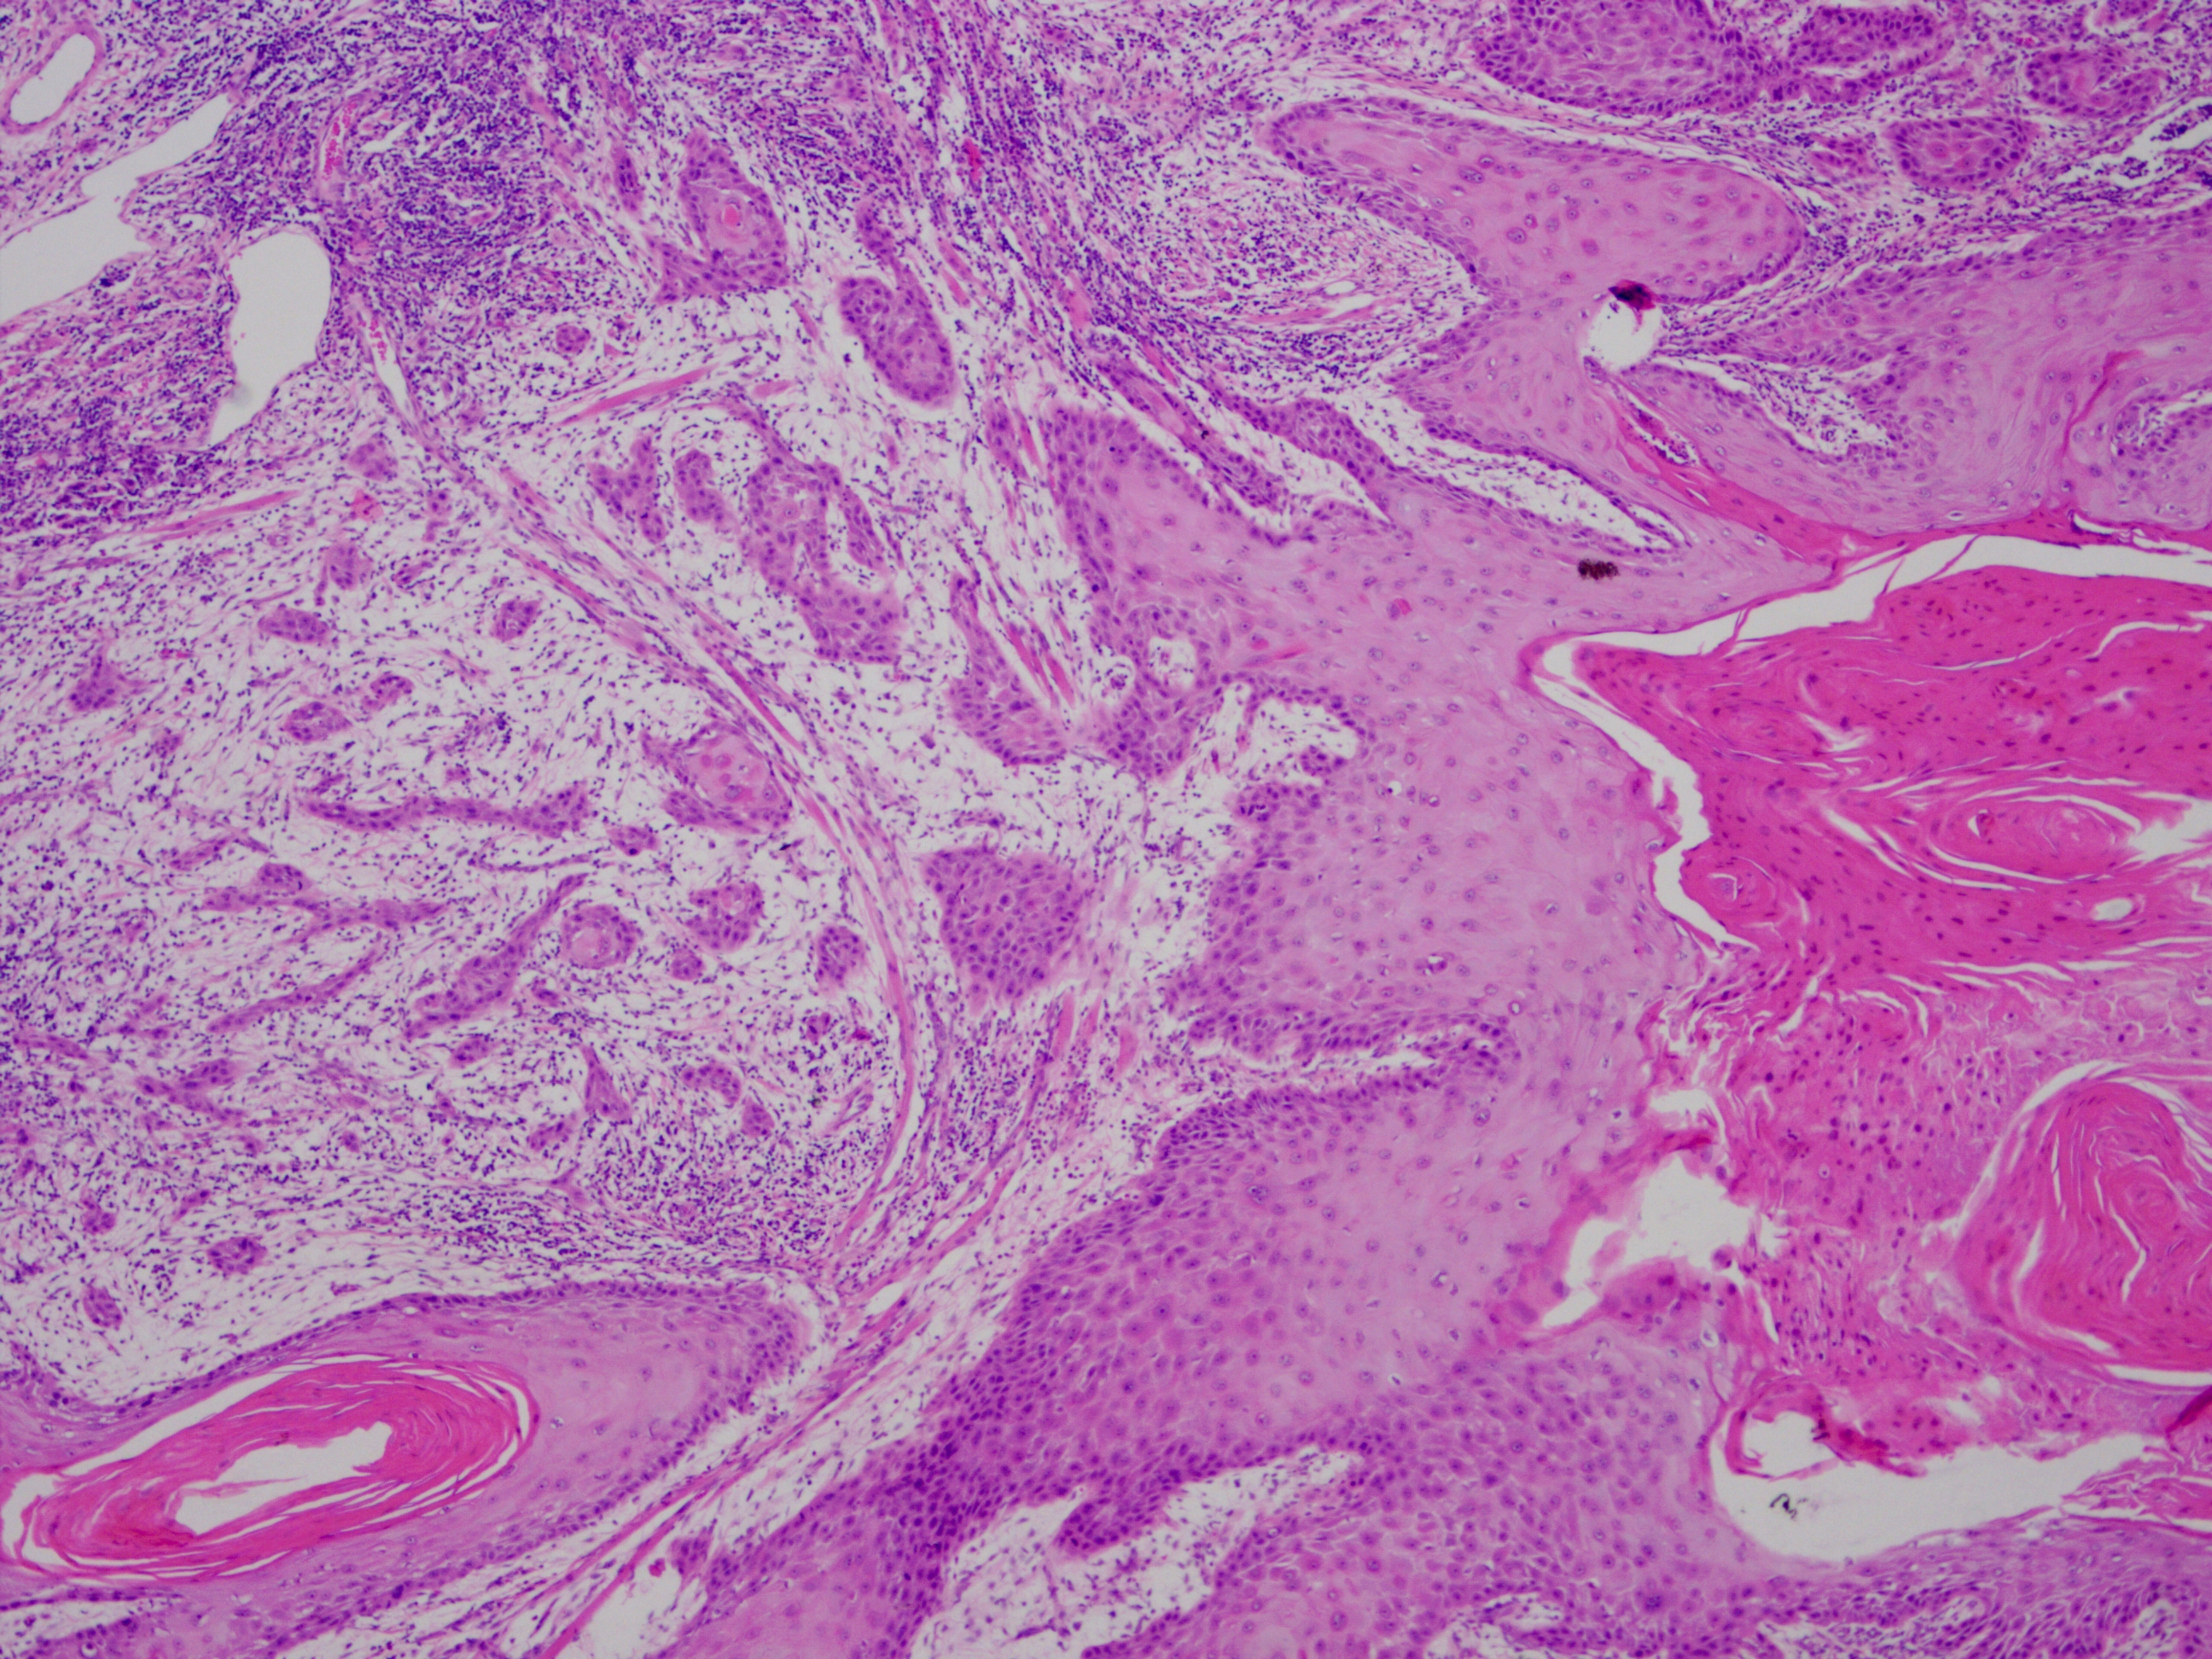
(H&E, 4× objective)
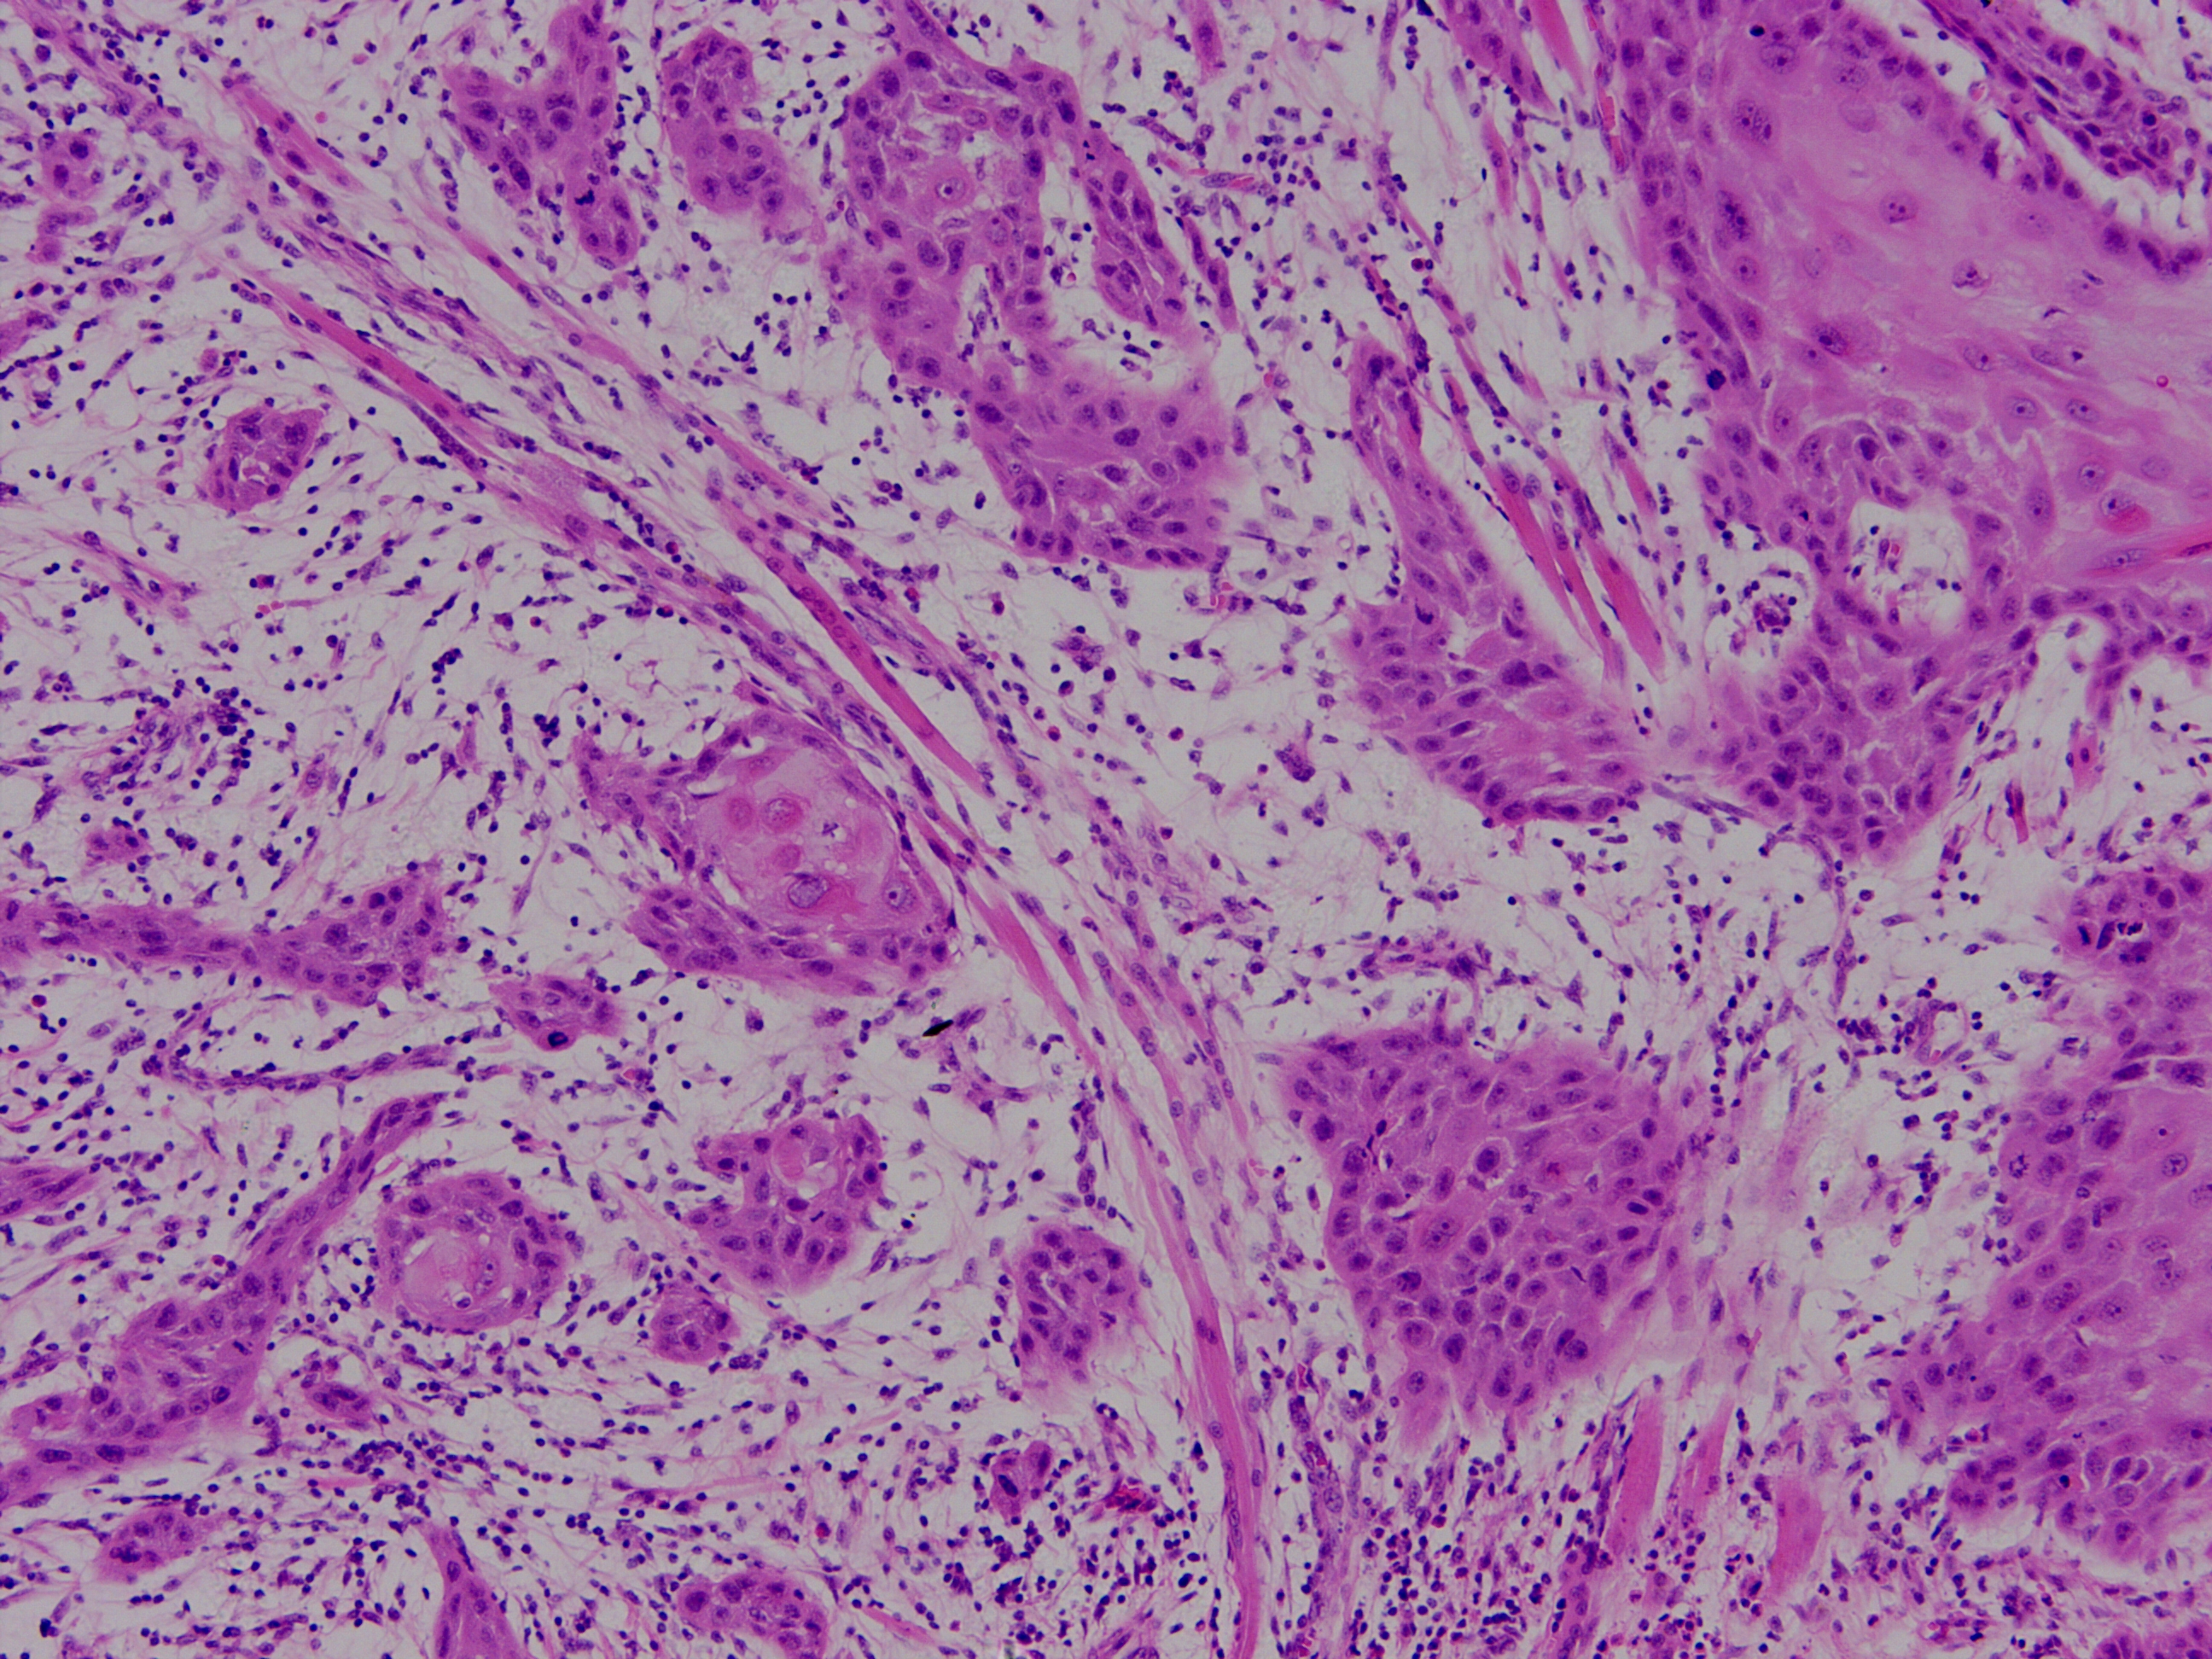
(H&E, 10× objective)
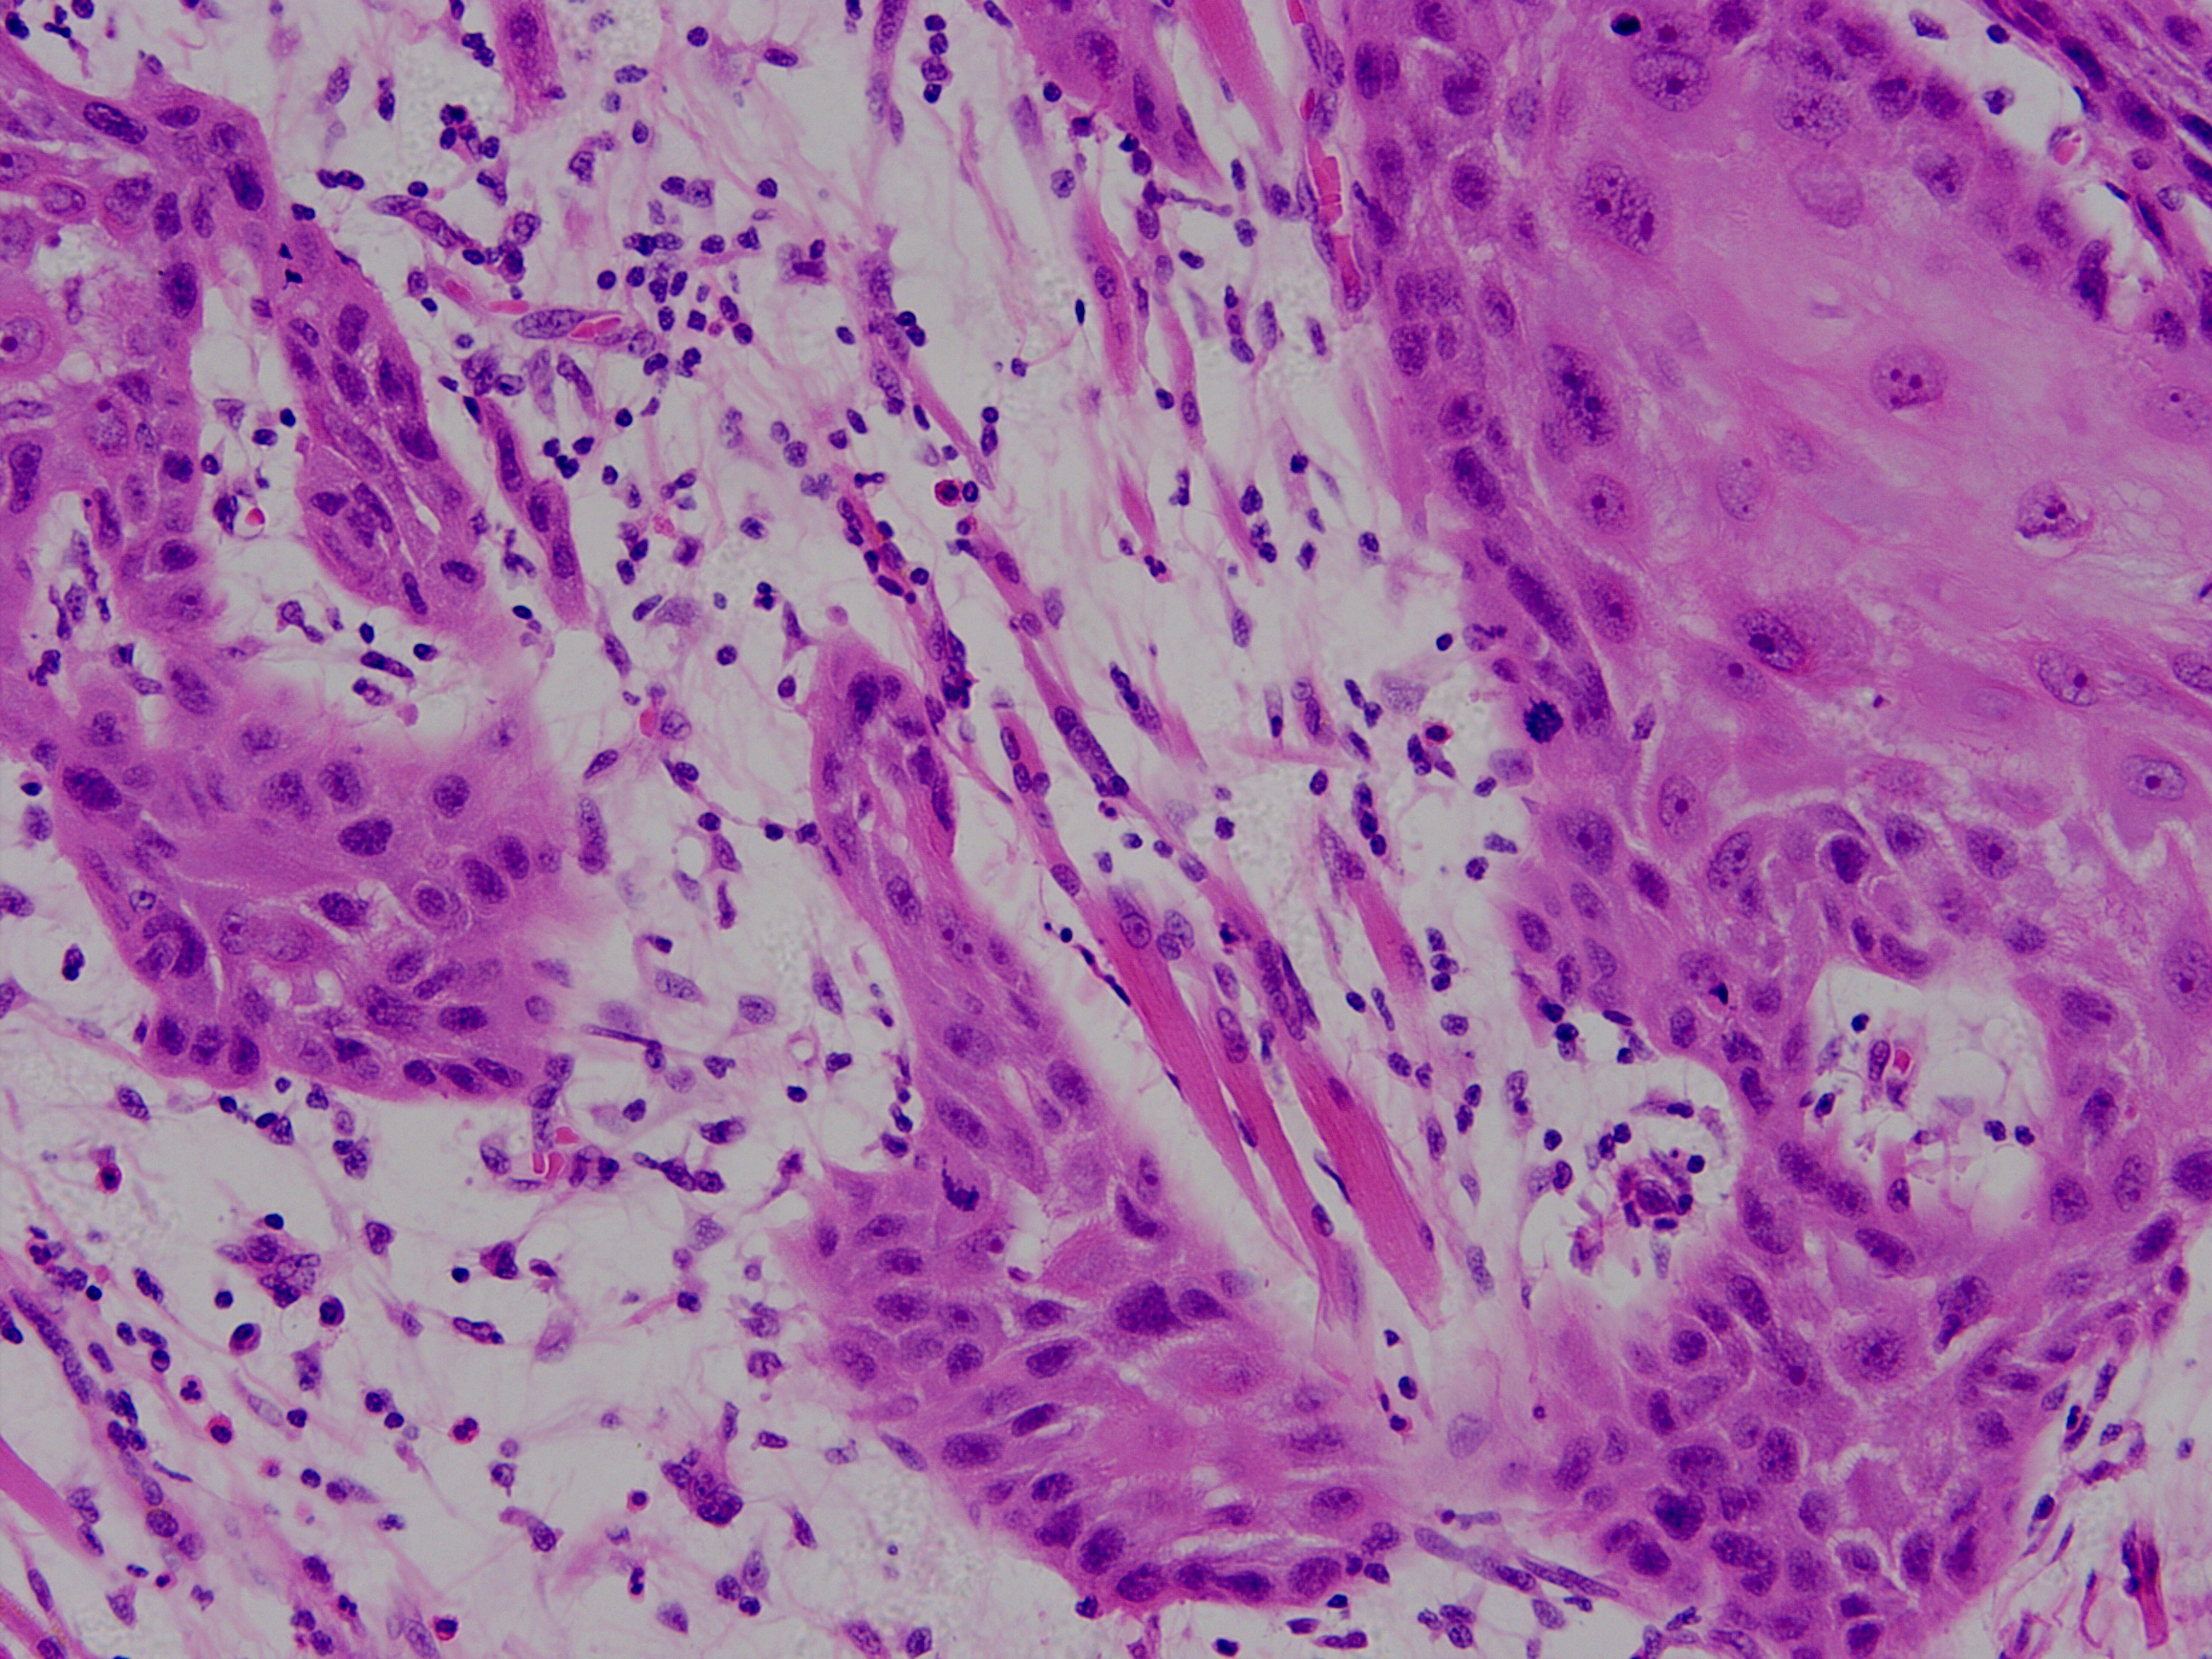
(H&E, 20× objective)
Formalin-fixed, paraffin-embedded tissue from the tongue, stained with H&E; three views of one area from the central part of the tumor.
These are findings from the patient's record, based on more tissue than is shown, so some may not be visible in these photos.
The patient's tumor was reported as squamous cell carcinoma (SCC), moderately differentiated. There is no record of vascular invasion, perineural invasion or lymph node metastasis. The surgical margin was clear of tumor.